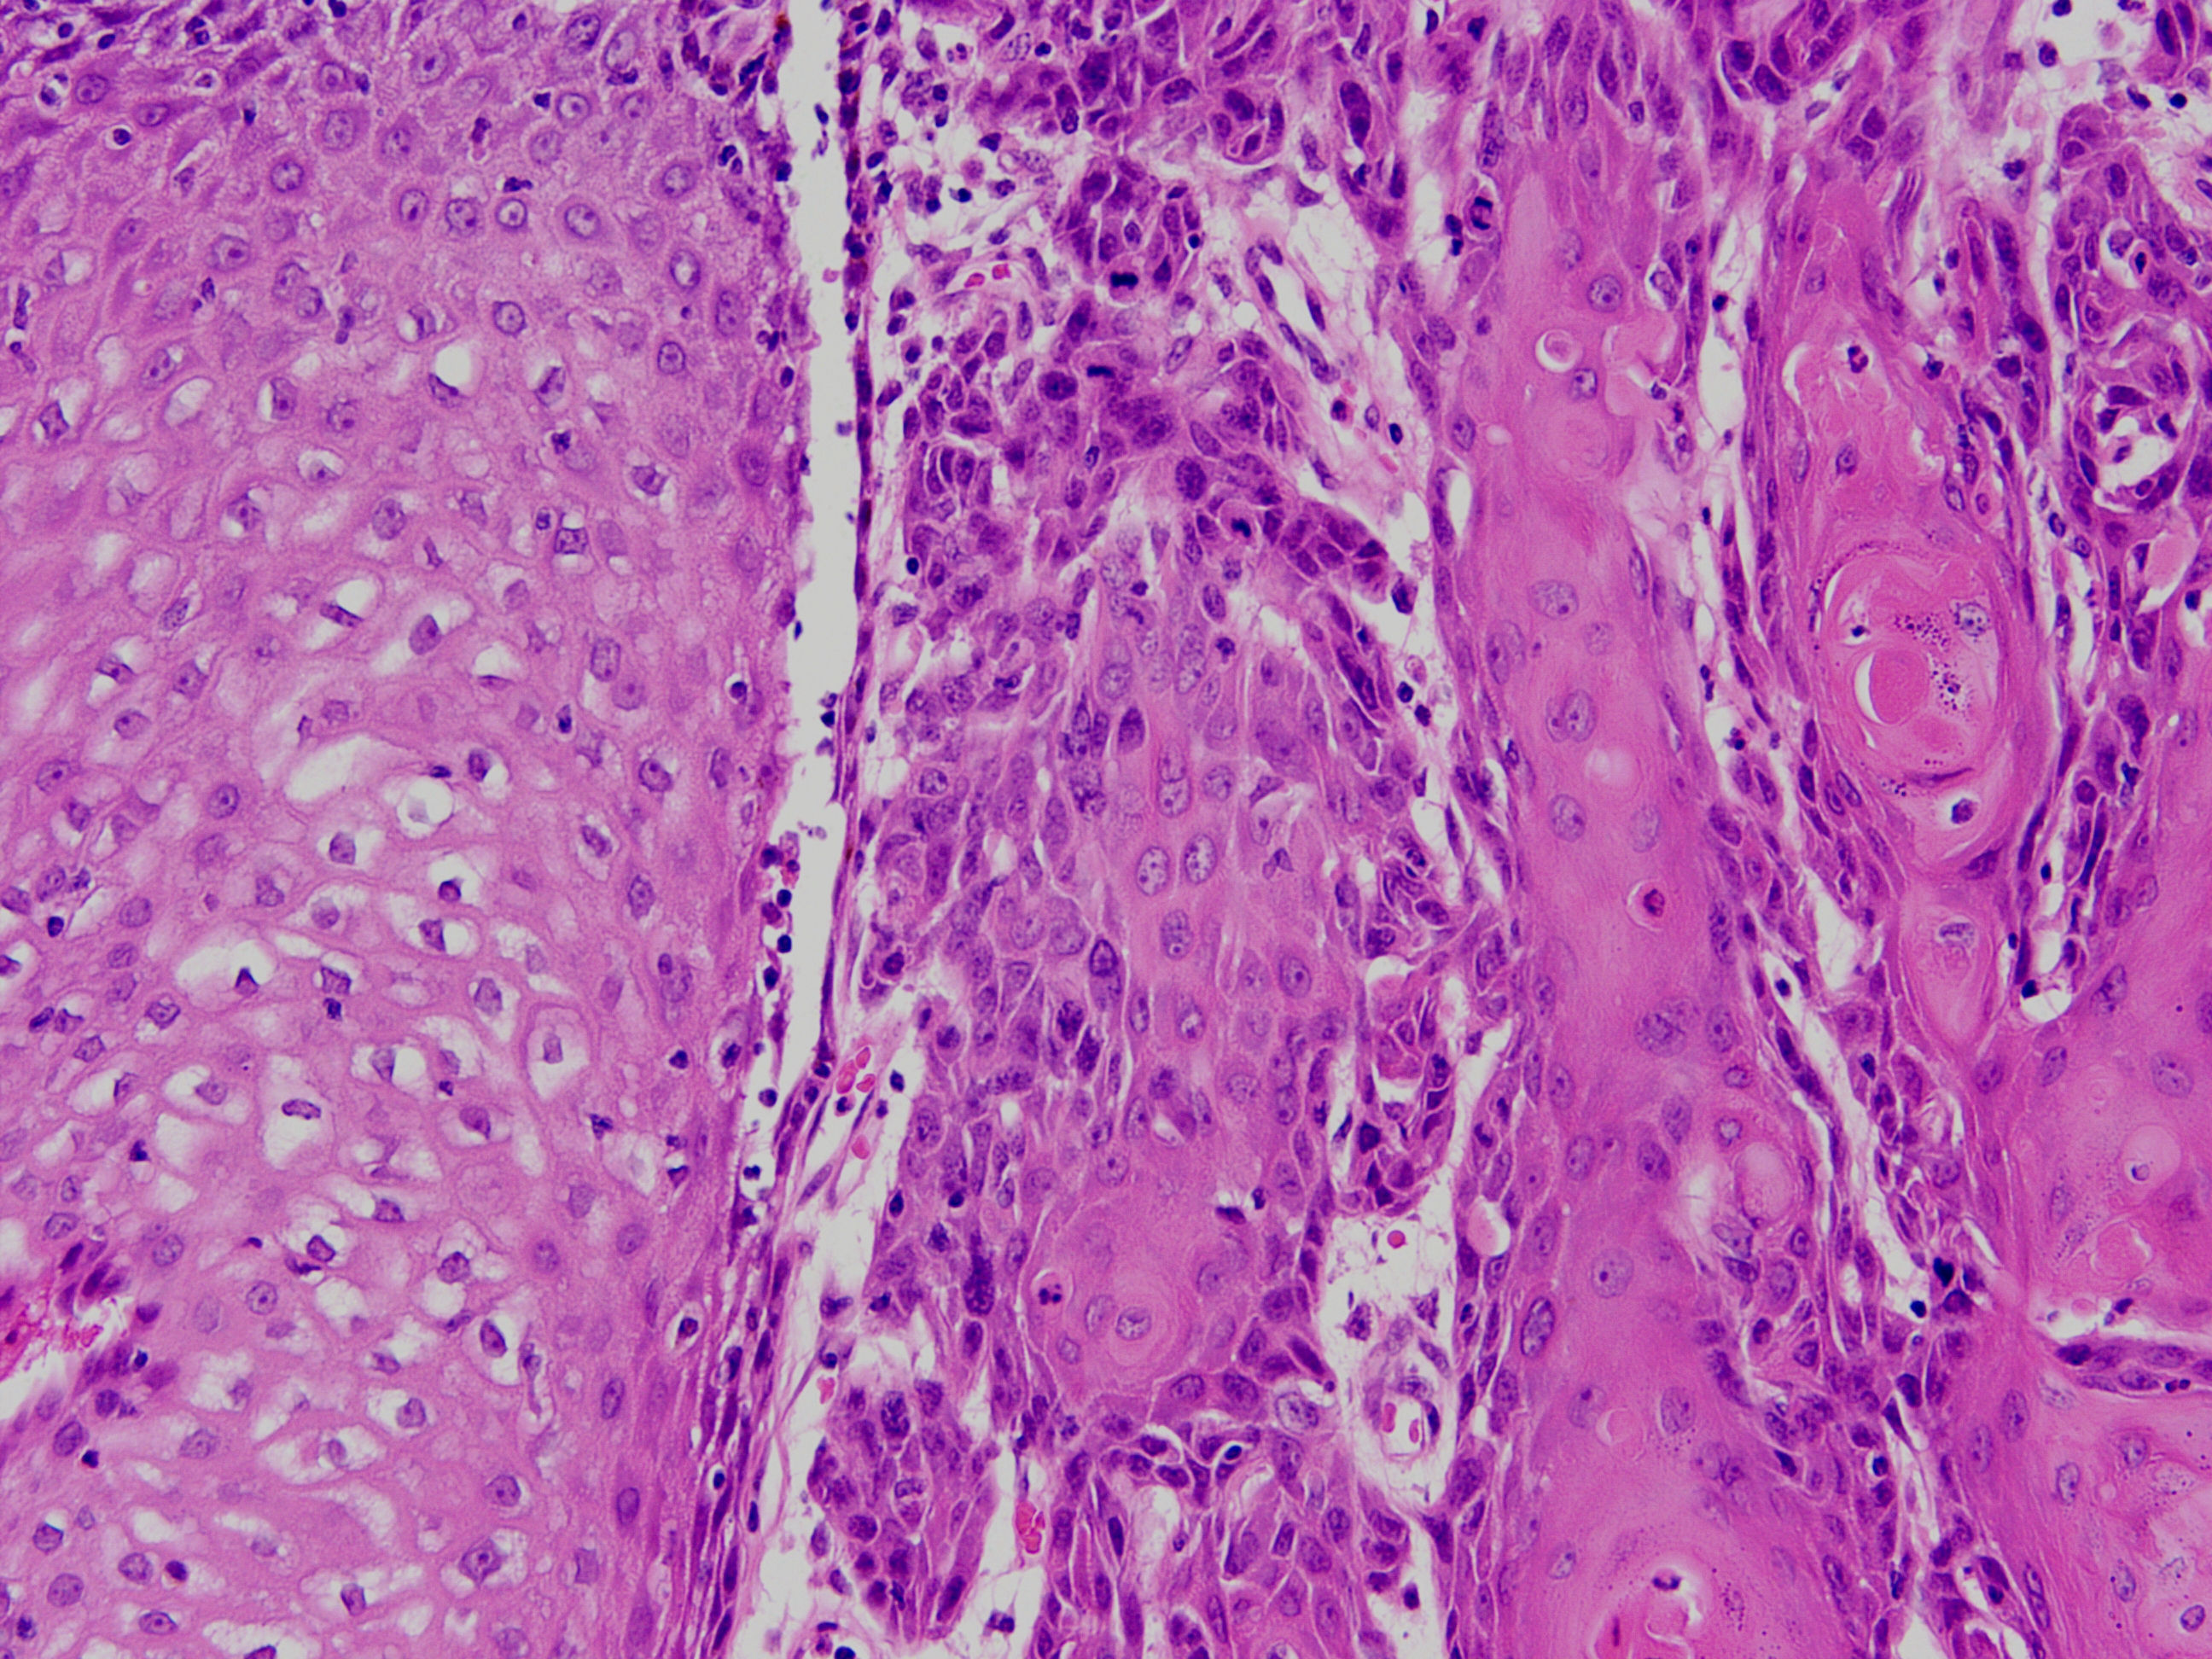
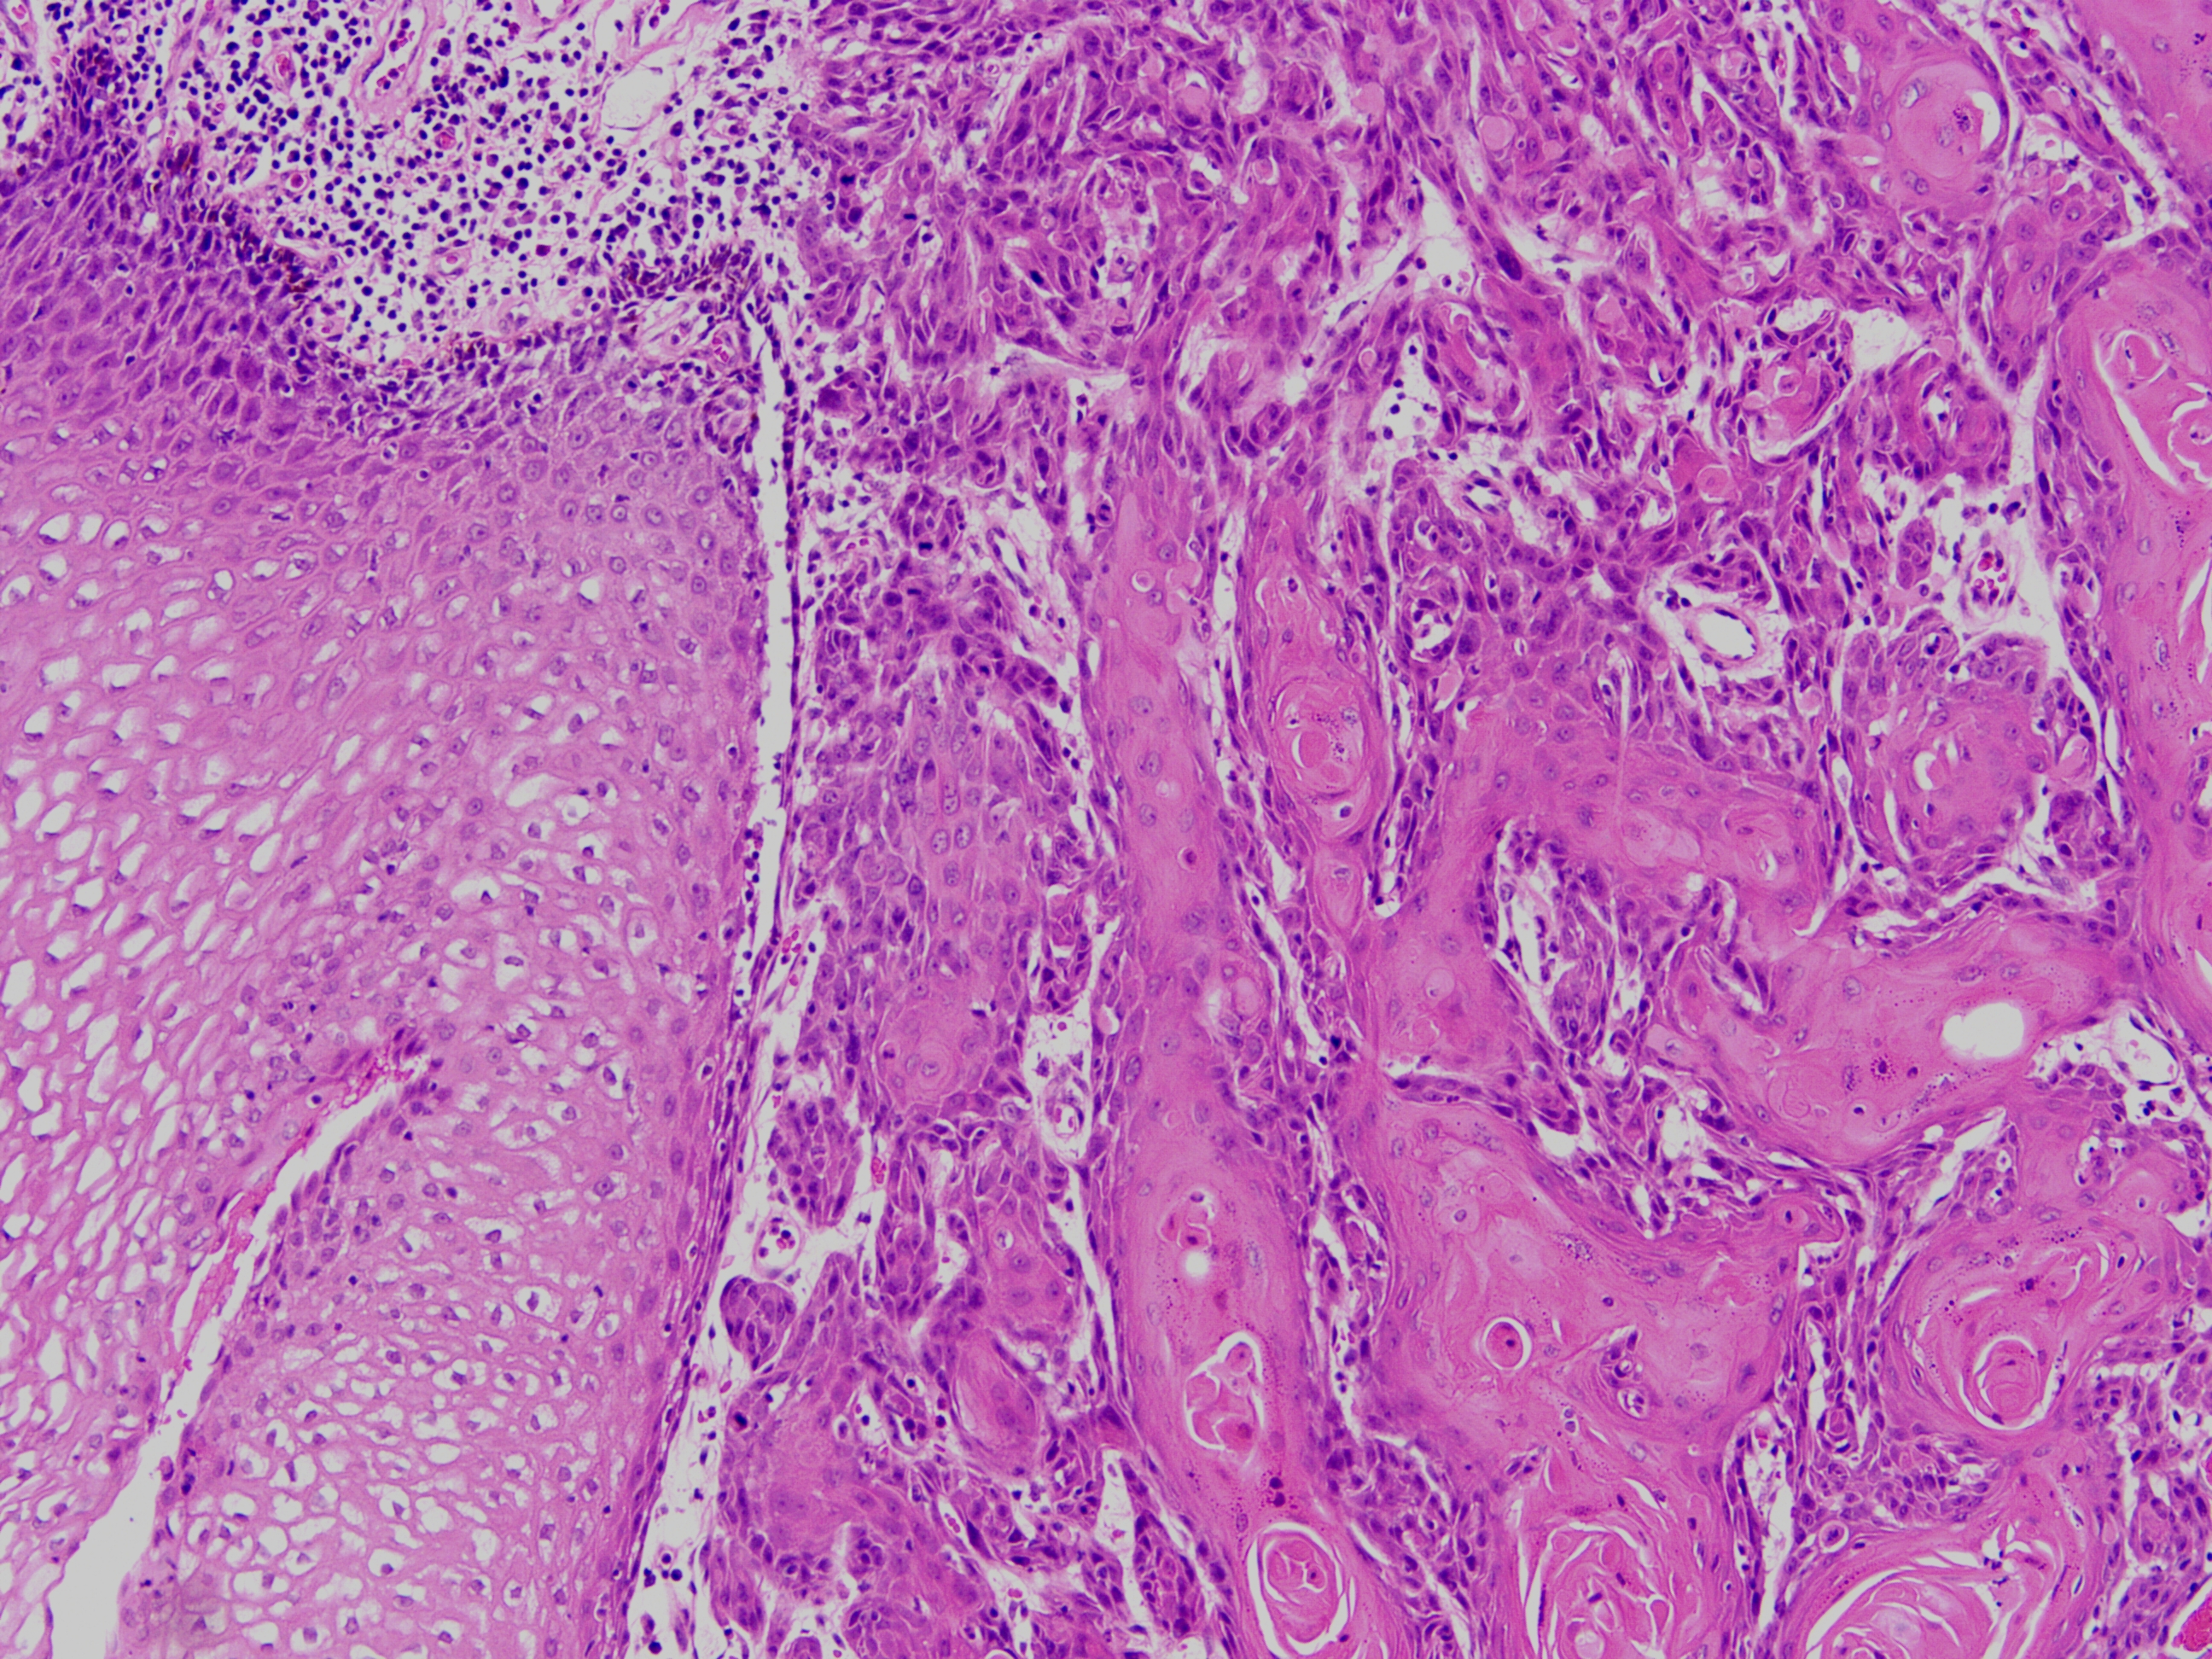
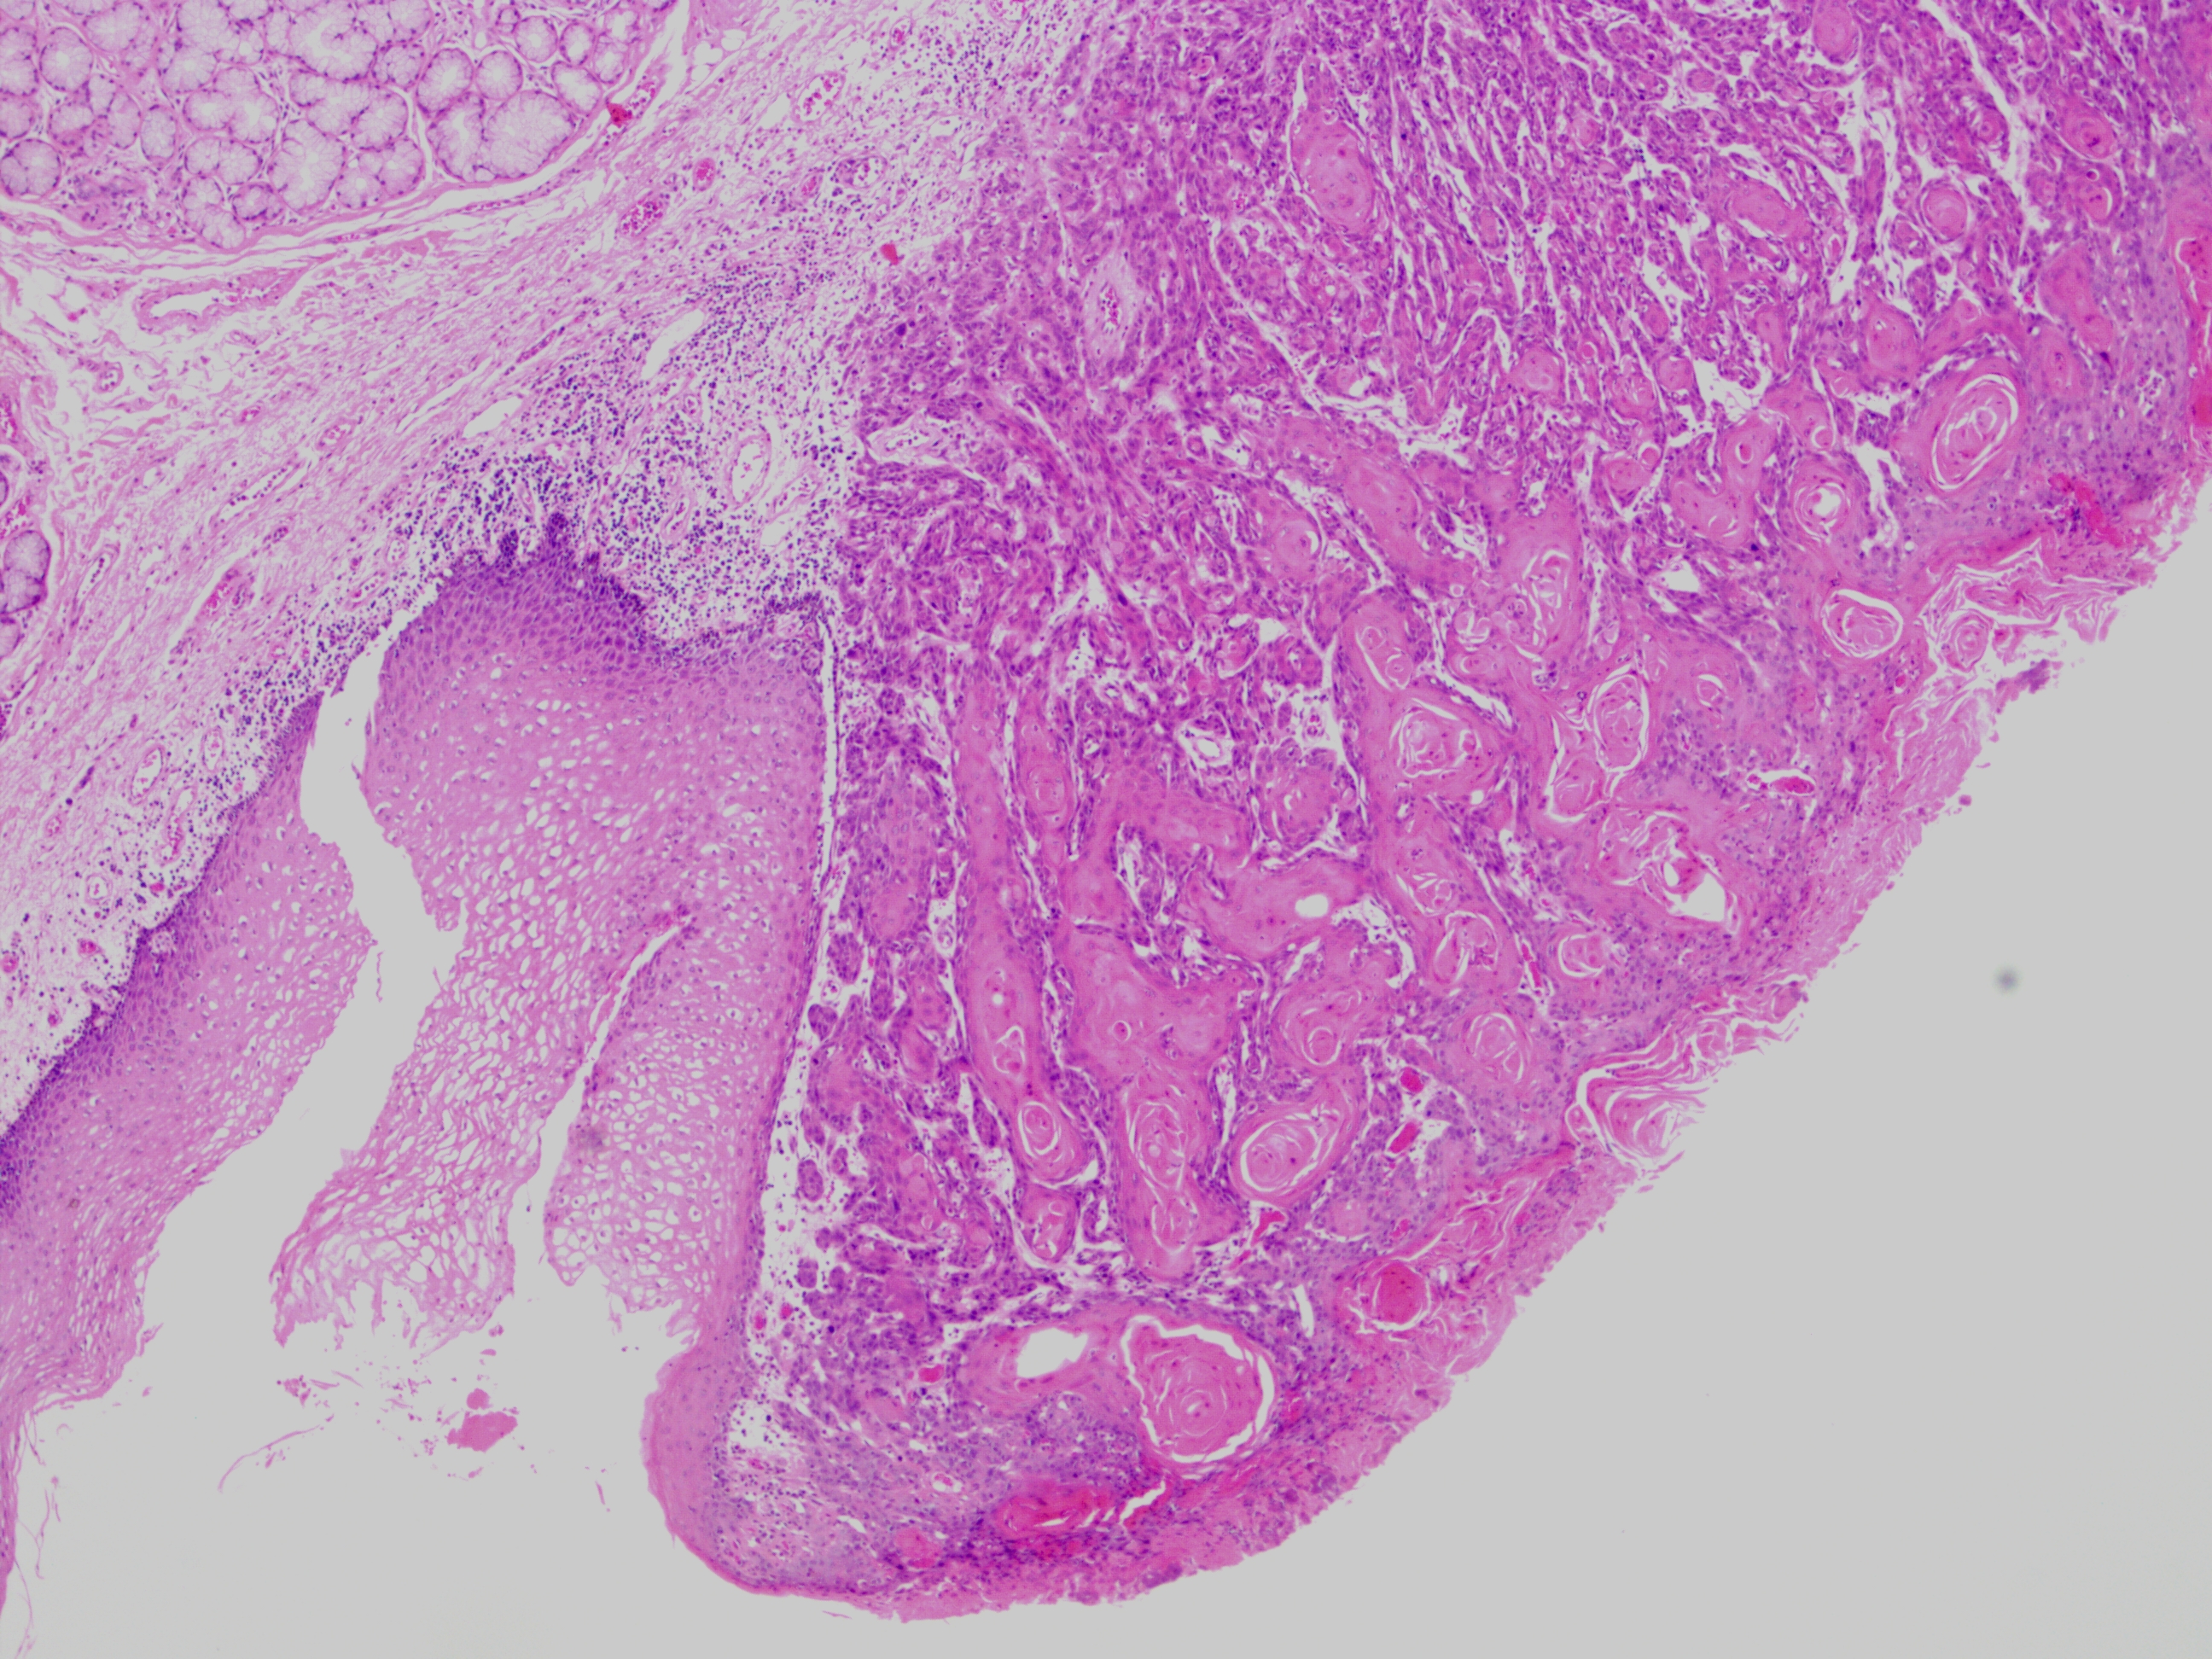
Light microscopy, hematoxylin and eosin stain, tissue from the gingiva or jaw. In view is the lesion with objectives of 20×, 10× and 4×, in that order.
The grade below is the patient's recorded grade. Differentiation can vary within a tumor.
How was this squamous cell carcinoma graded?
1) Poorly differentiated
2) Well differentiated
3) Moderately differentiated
Moderately differentiated (option 3).